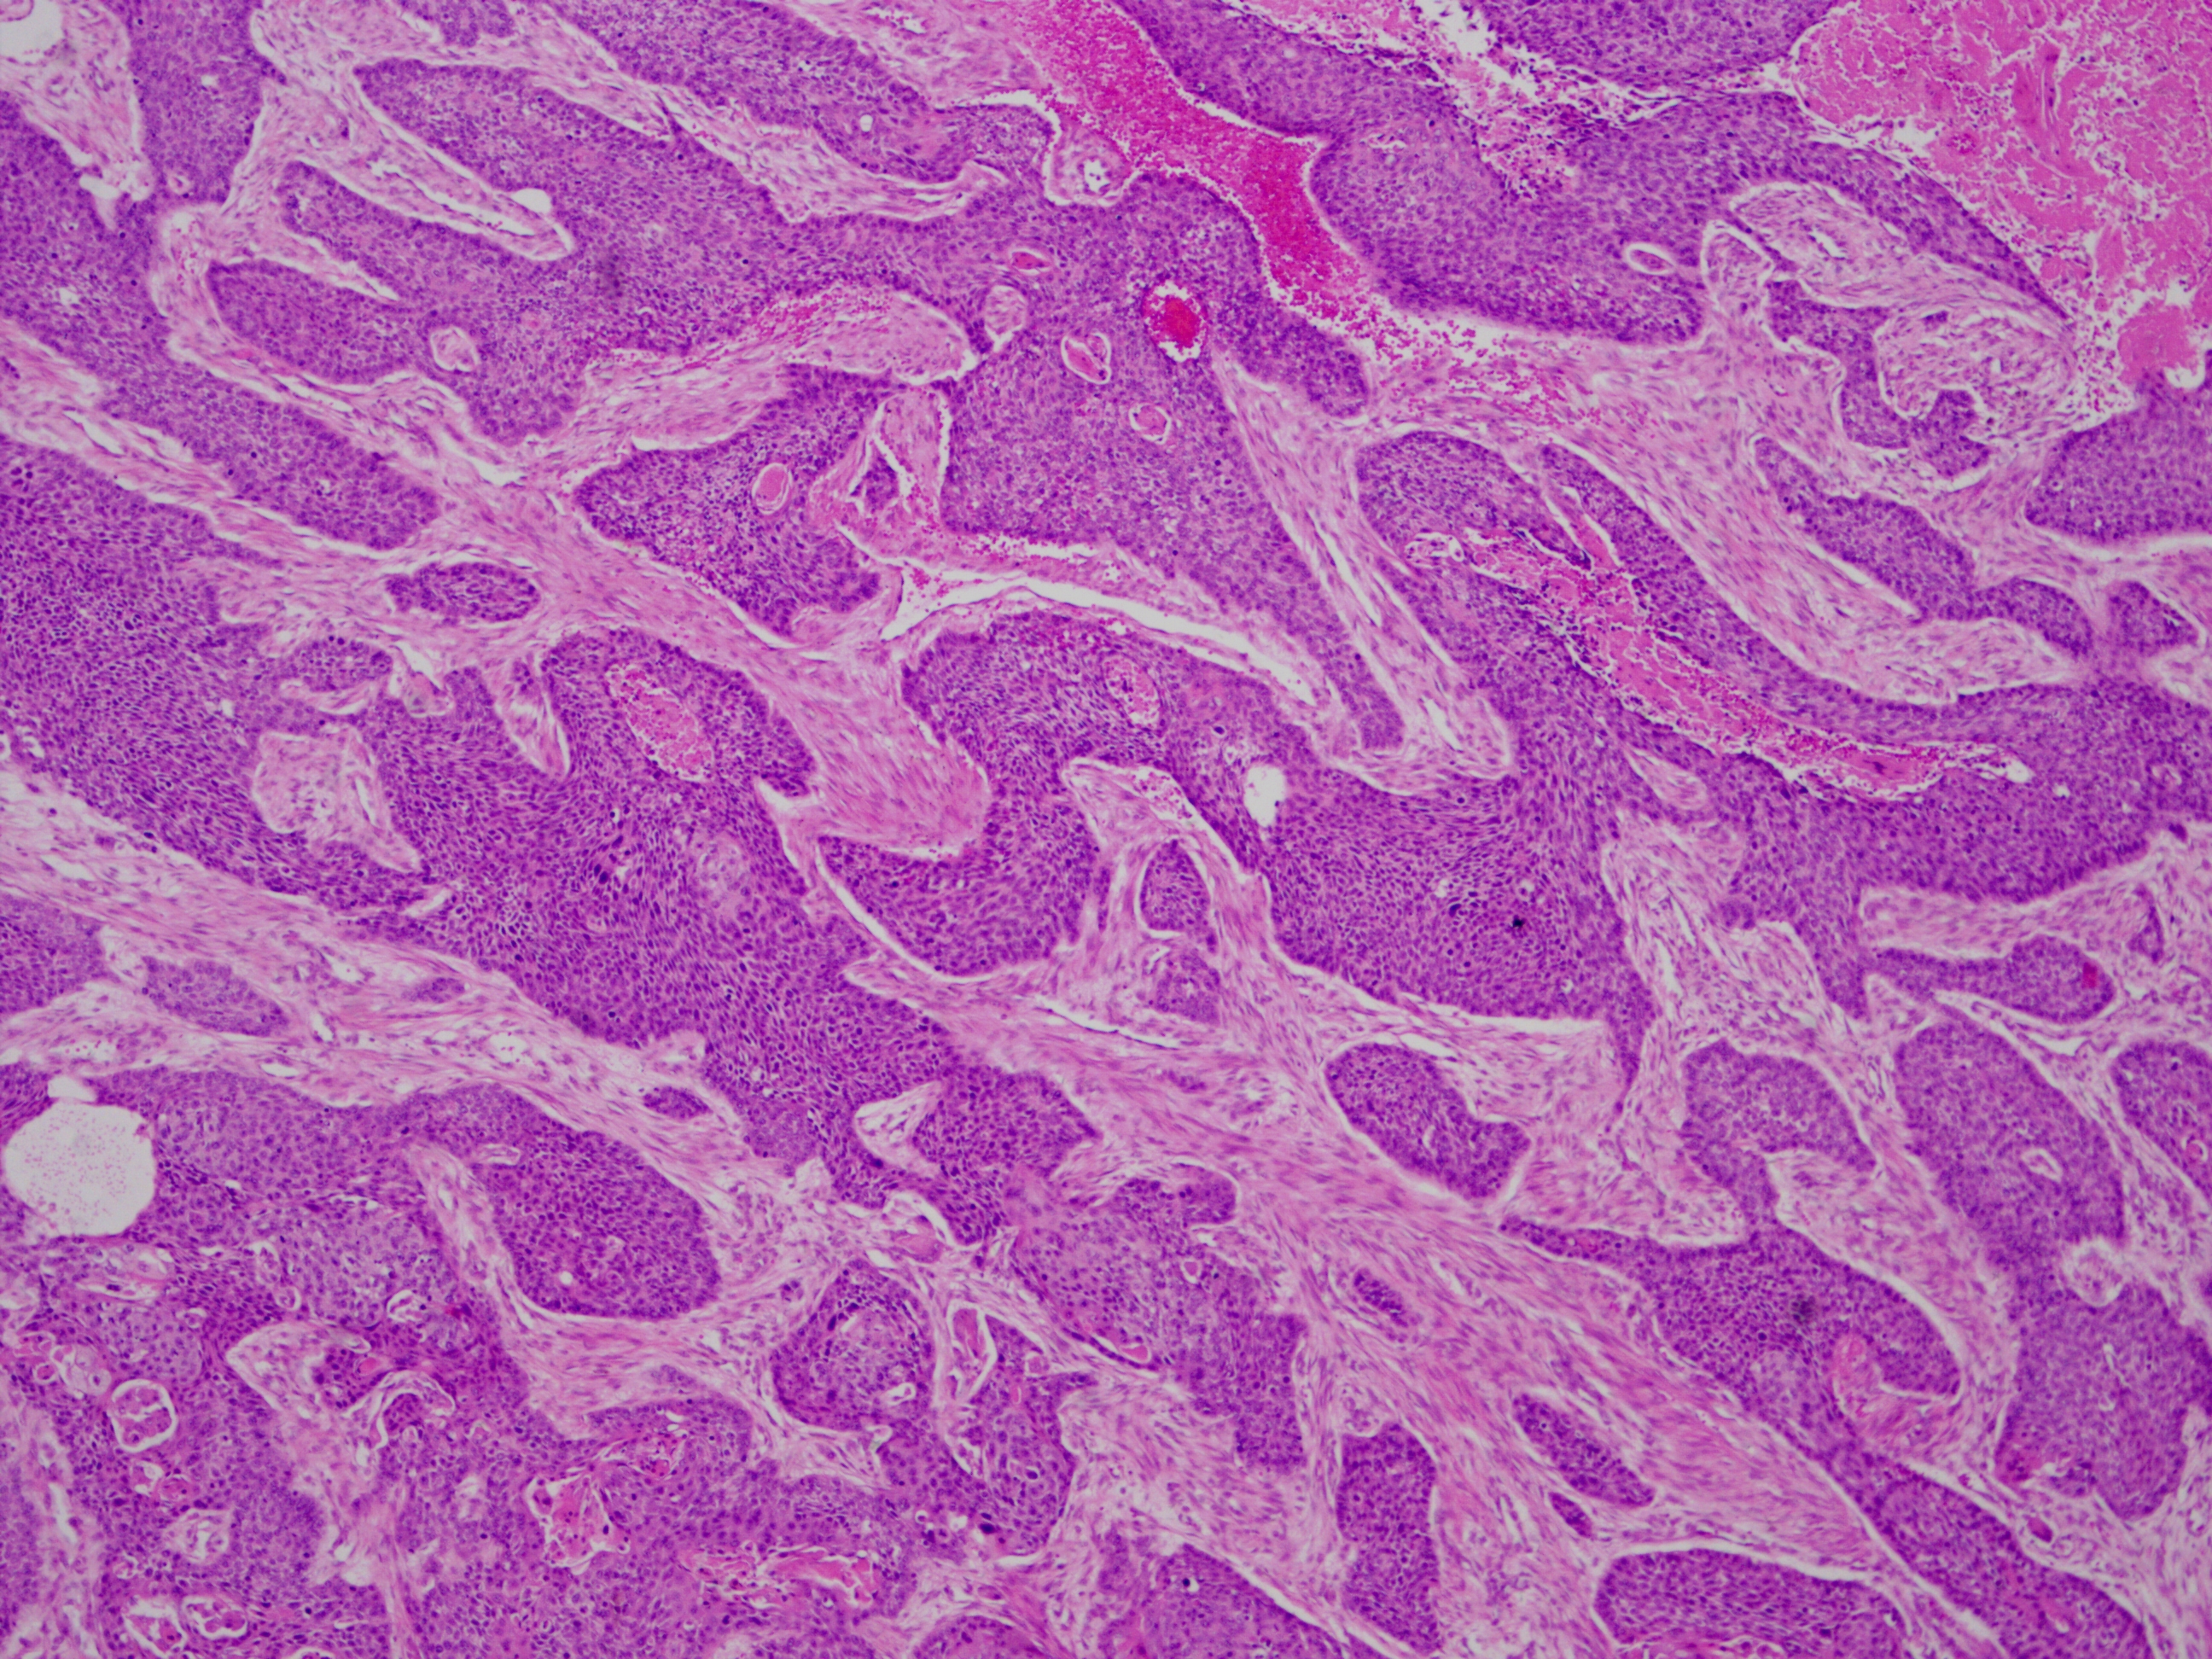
Image 1: H&E stain, 4x objective.
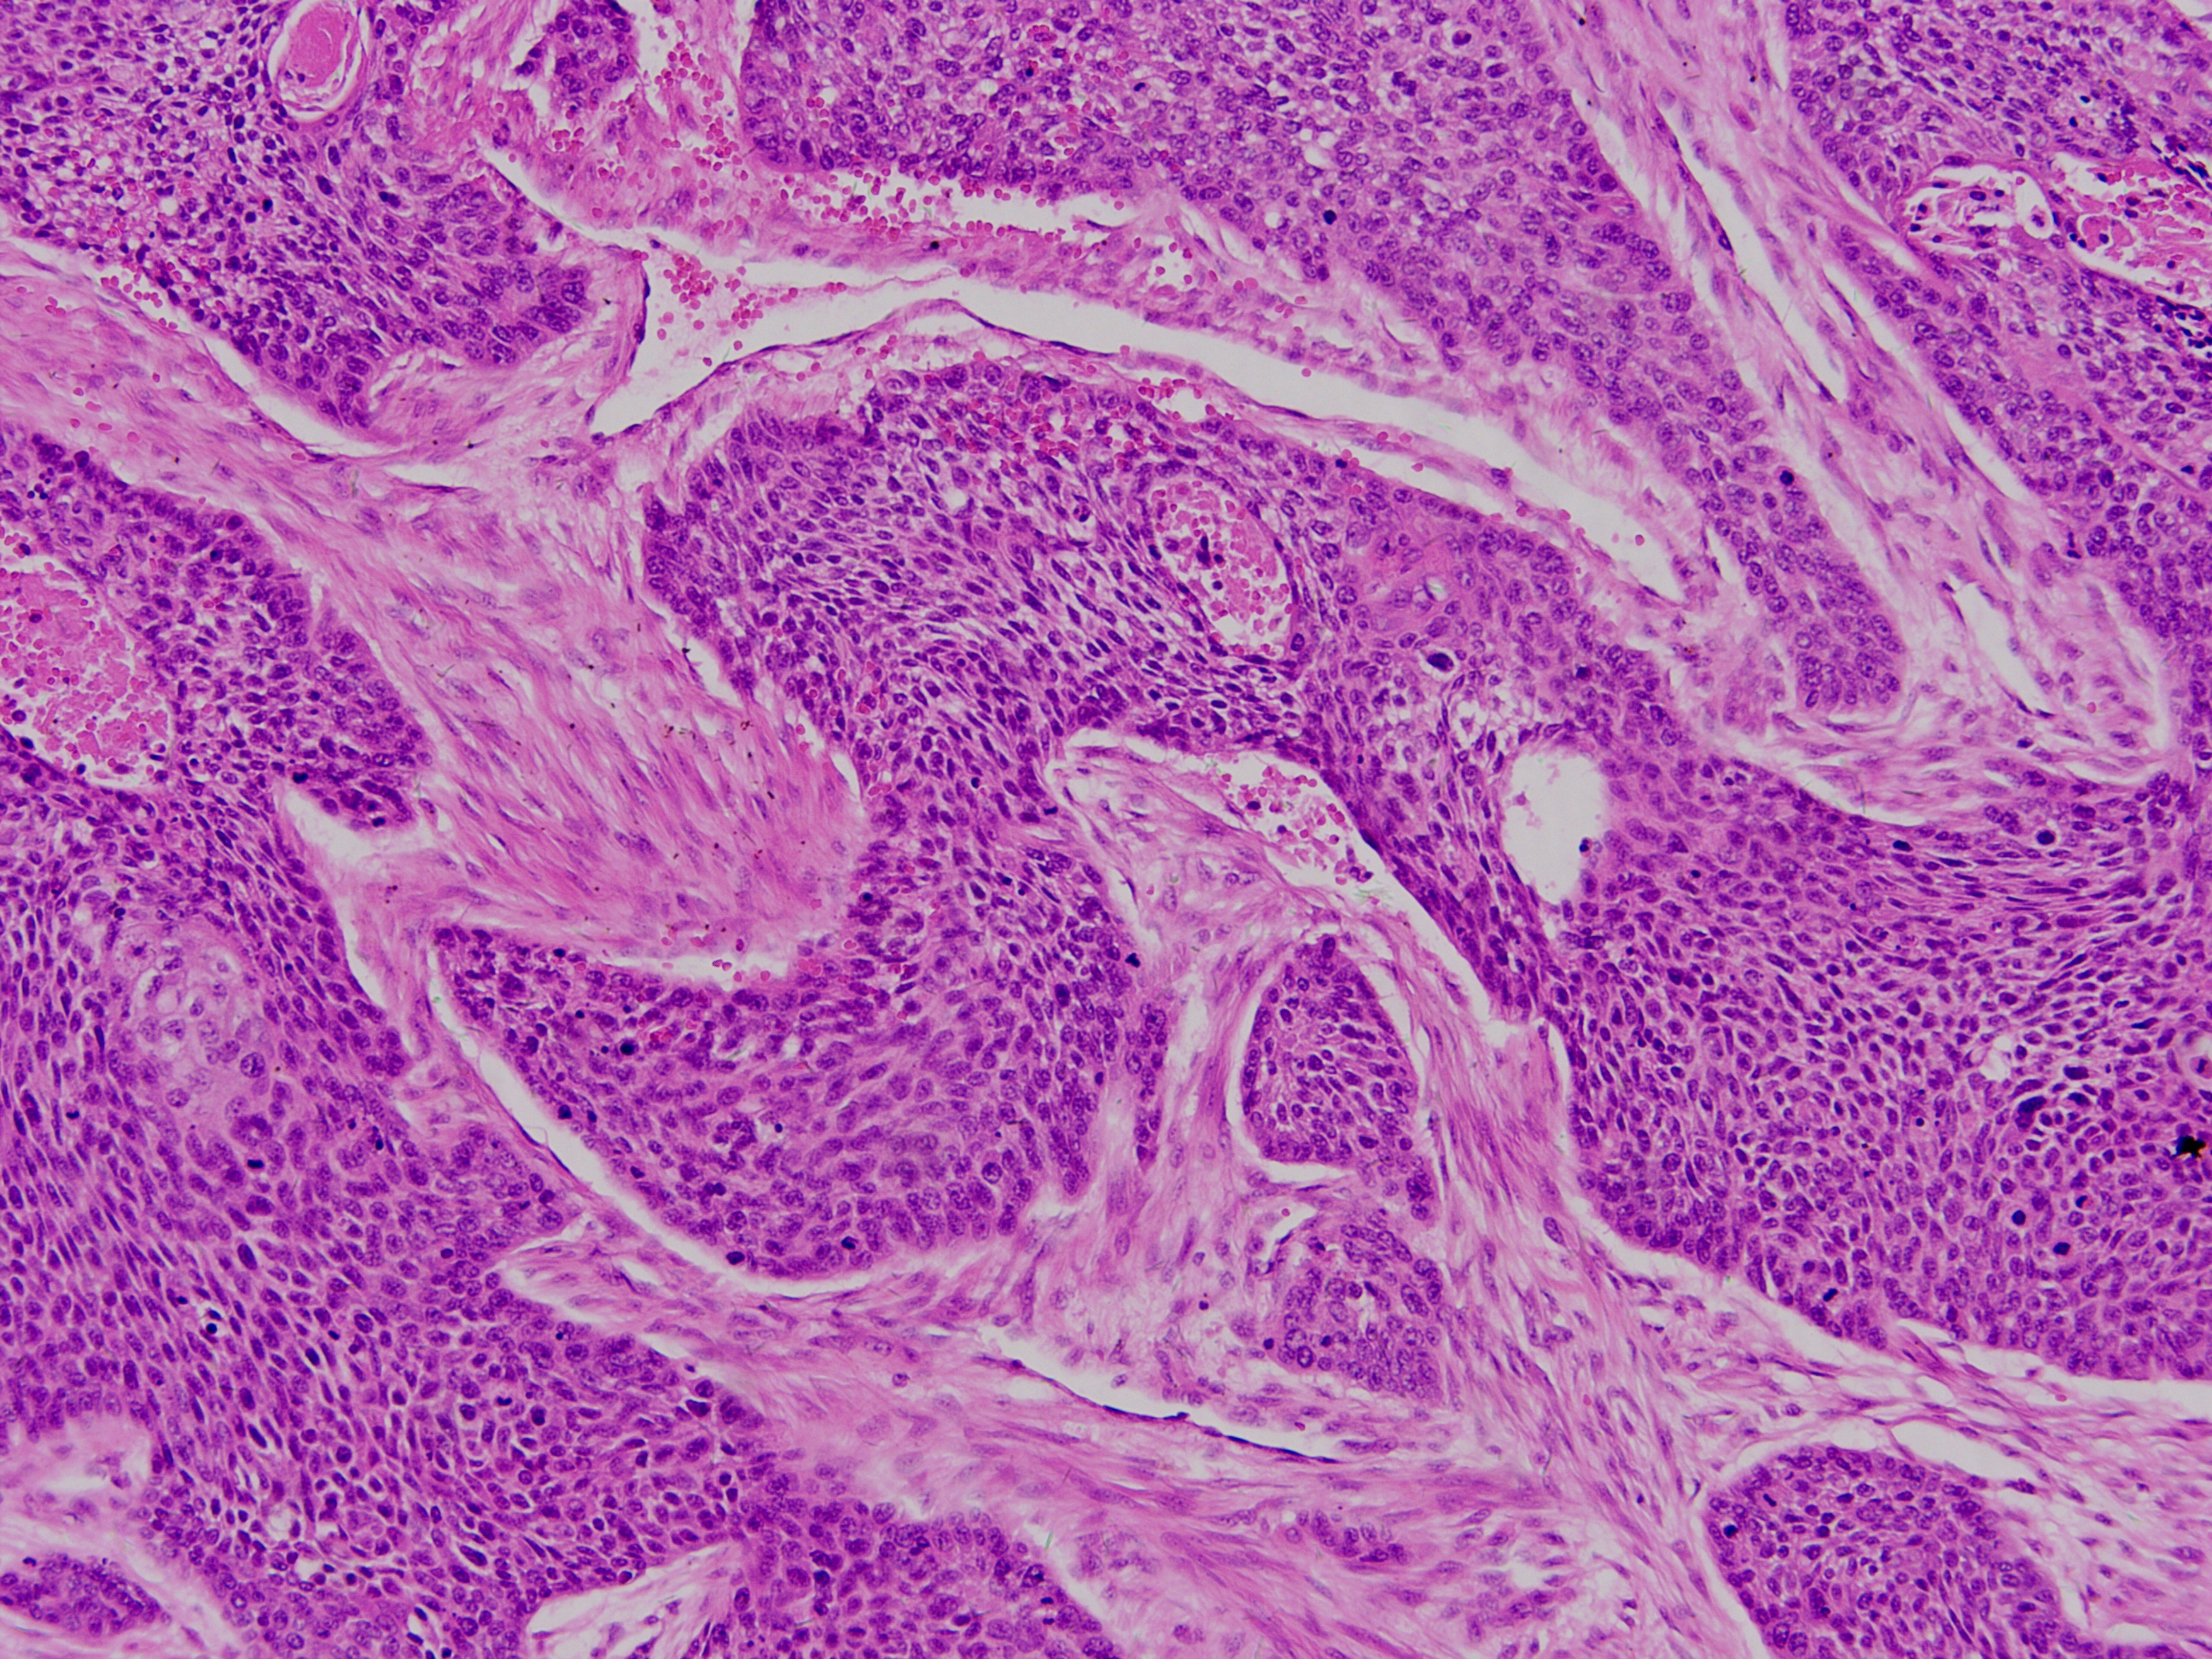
Image 2: H&E stain, 10x objective.
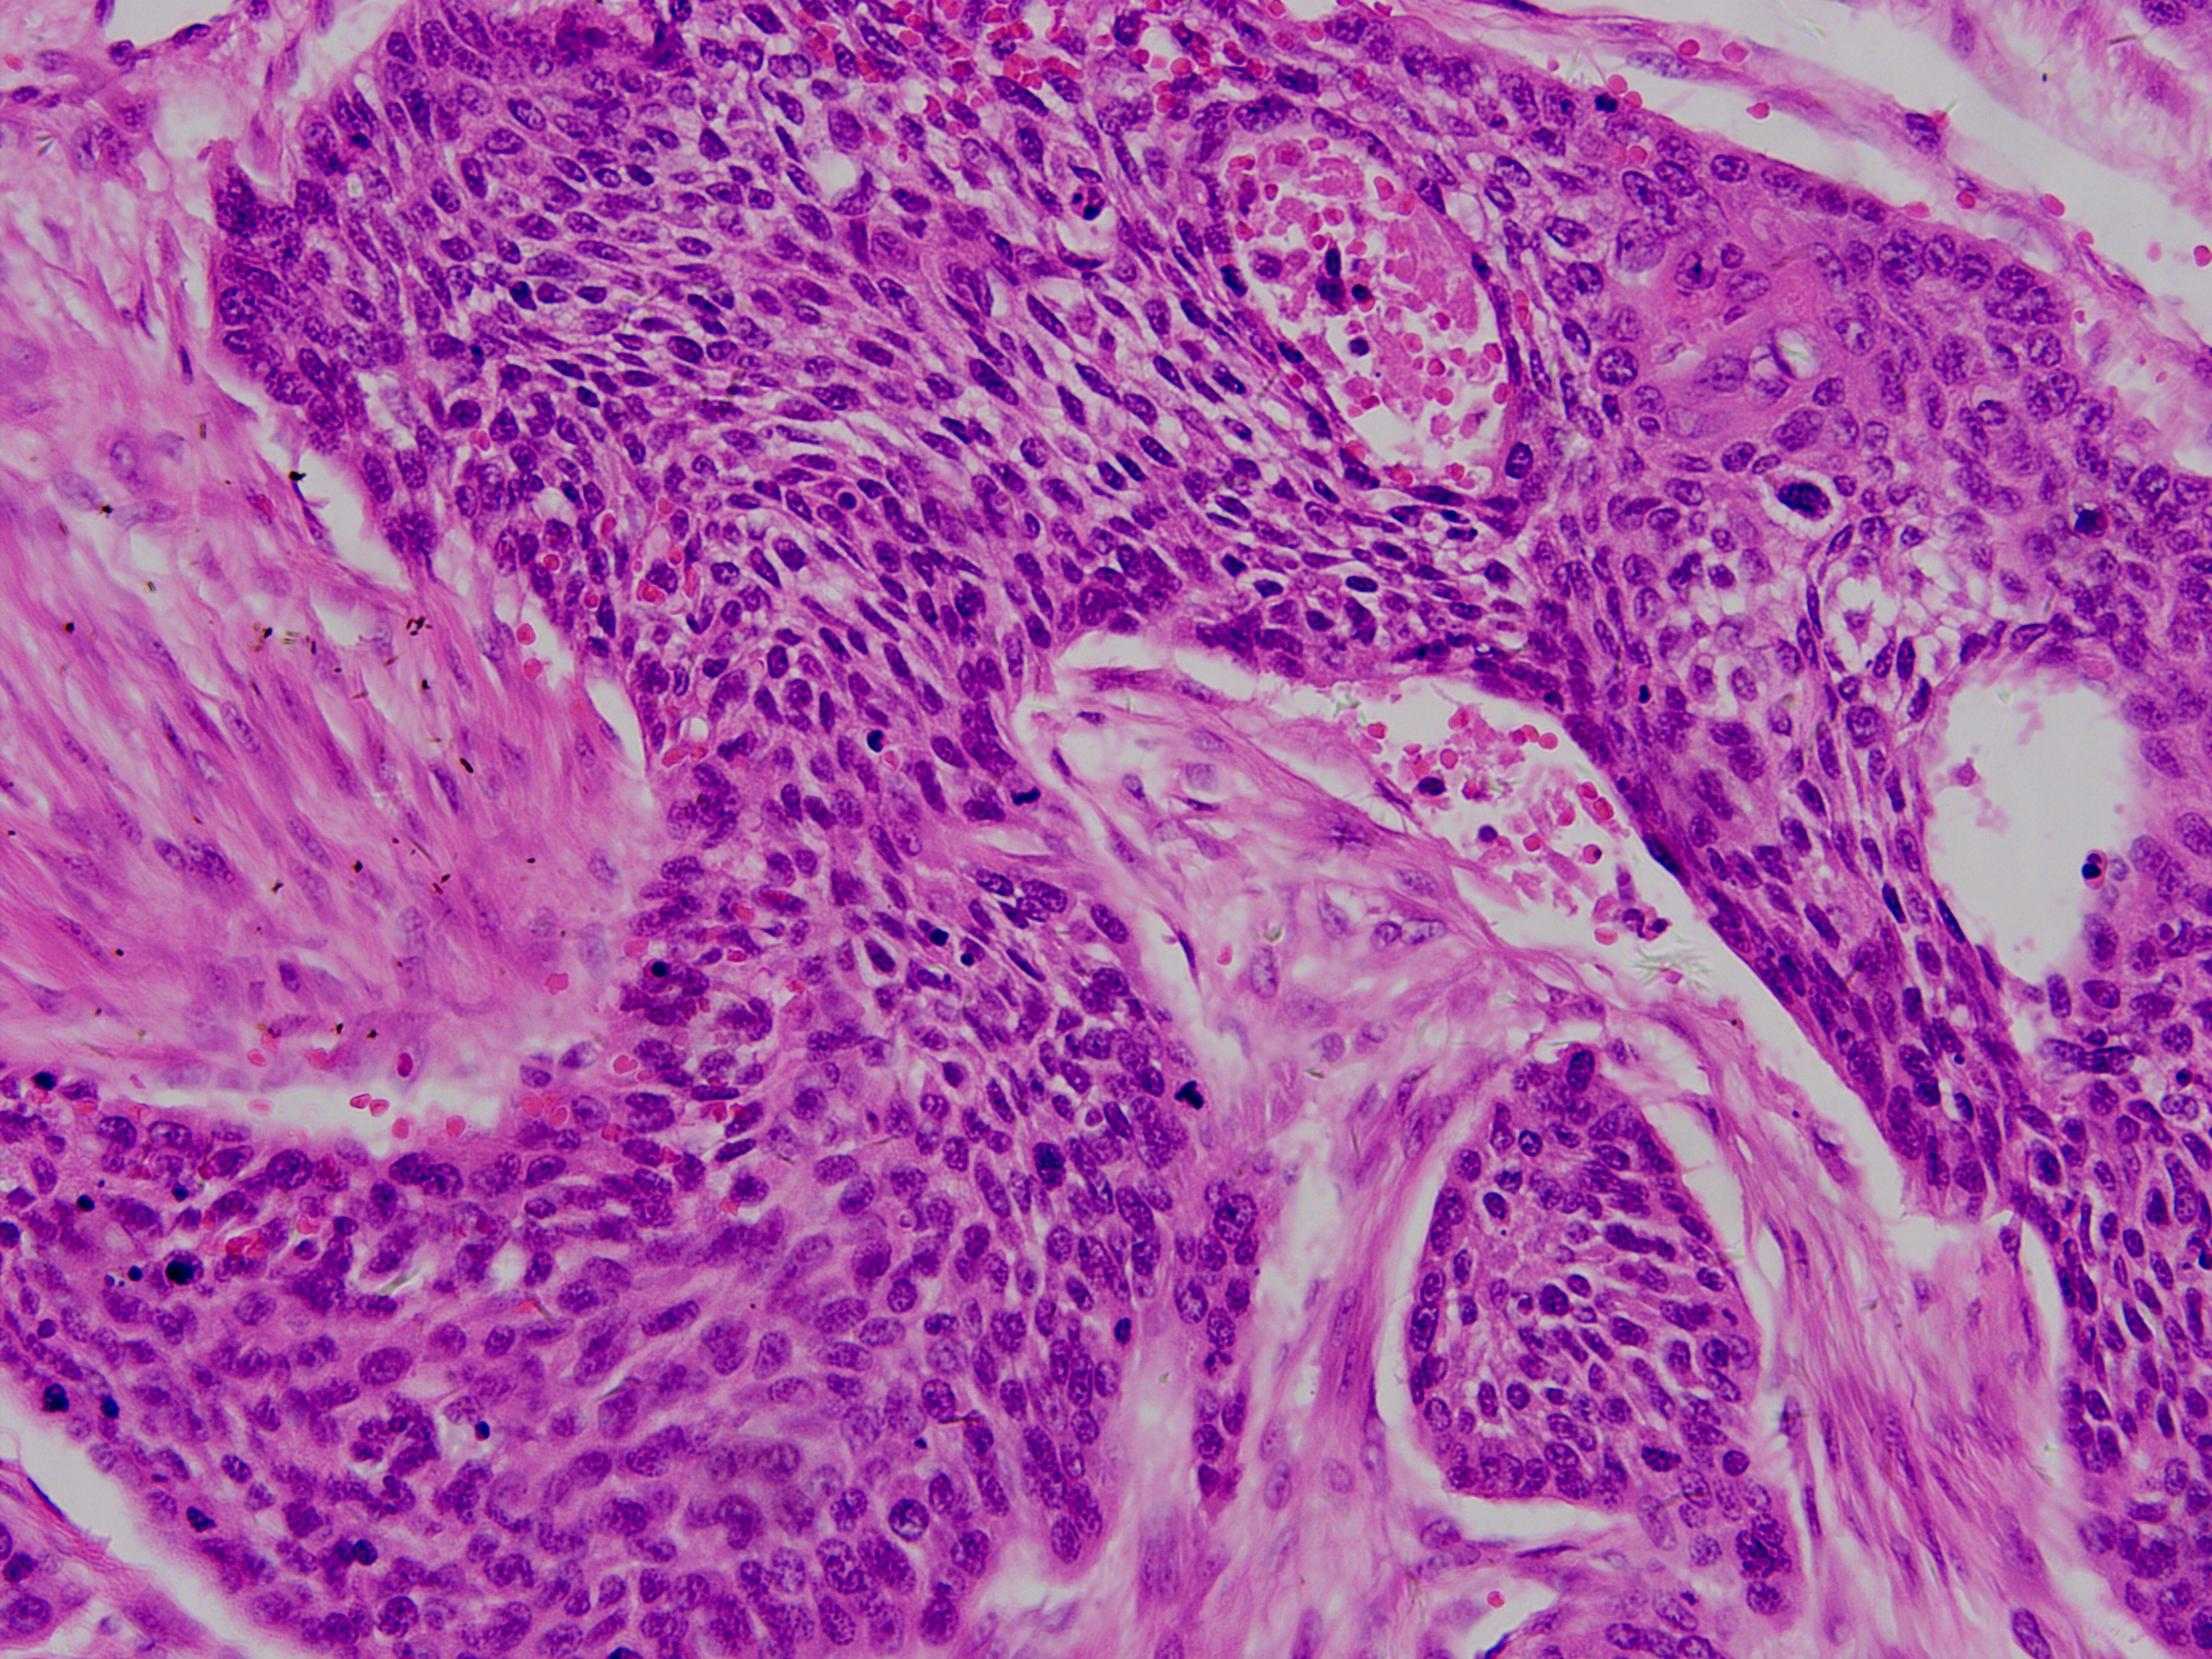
Image 3: H&E stain, 20x objective.
Three views of one area: a lesion removed from the tongue, stained with H&E, showing the core of the tumor.
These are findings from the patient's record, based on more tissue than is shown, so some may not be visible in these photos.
{
  "diagnosis": "oral squamous cell carcinoma",
  "differentiation": "moderately differentiated",
  "recorded_in_chart": {
    "perineural_invasion": false,
    "vascular_invasion": true,
    "lymph_node_metastasis": true,
    "resection_margin": "clear of tumor"
  }
}